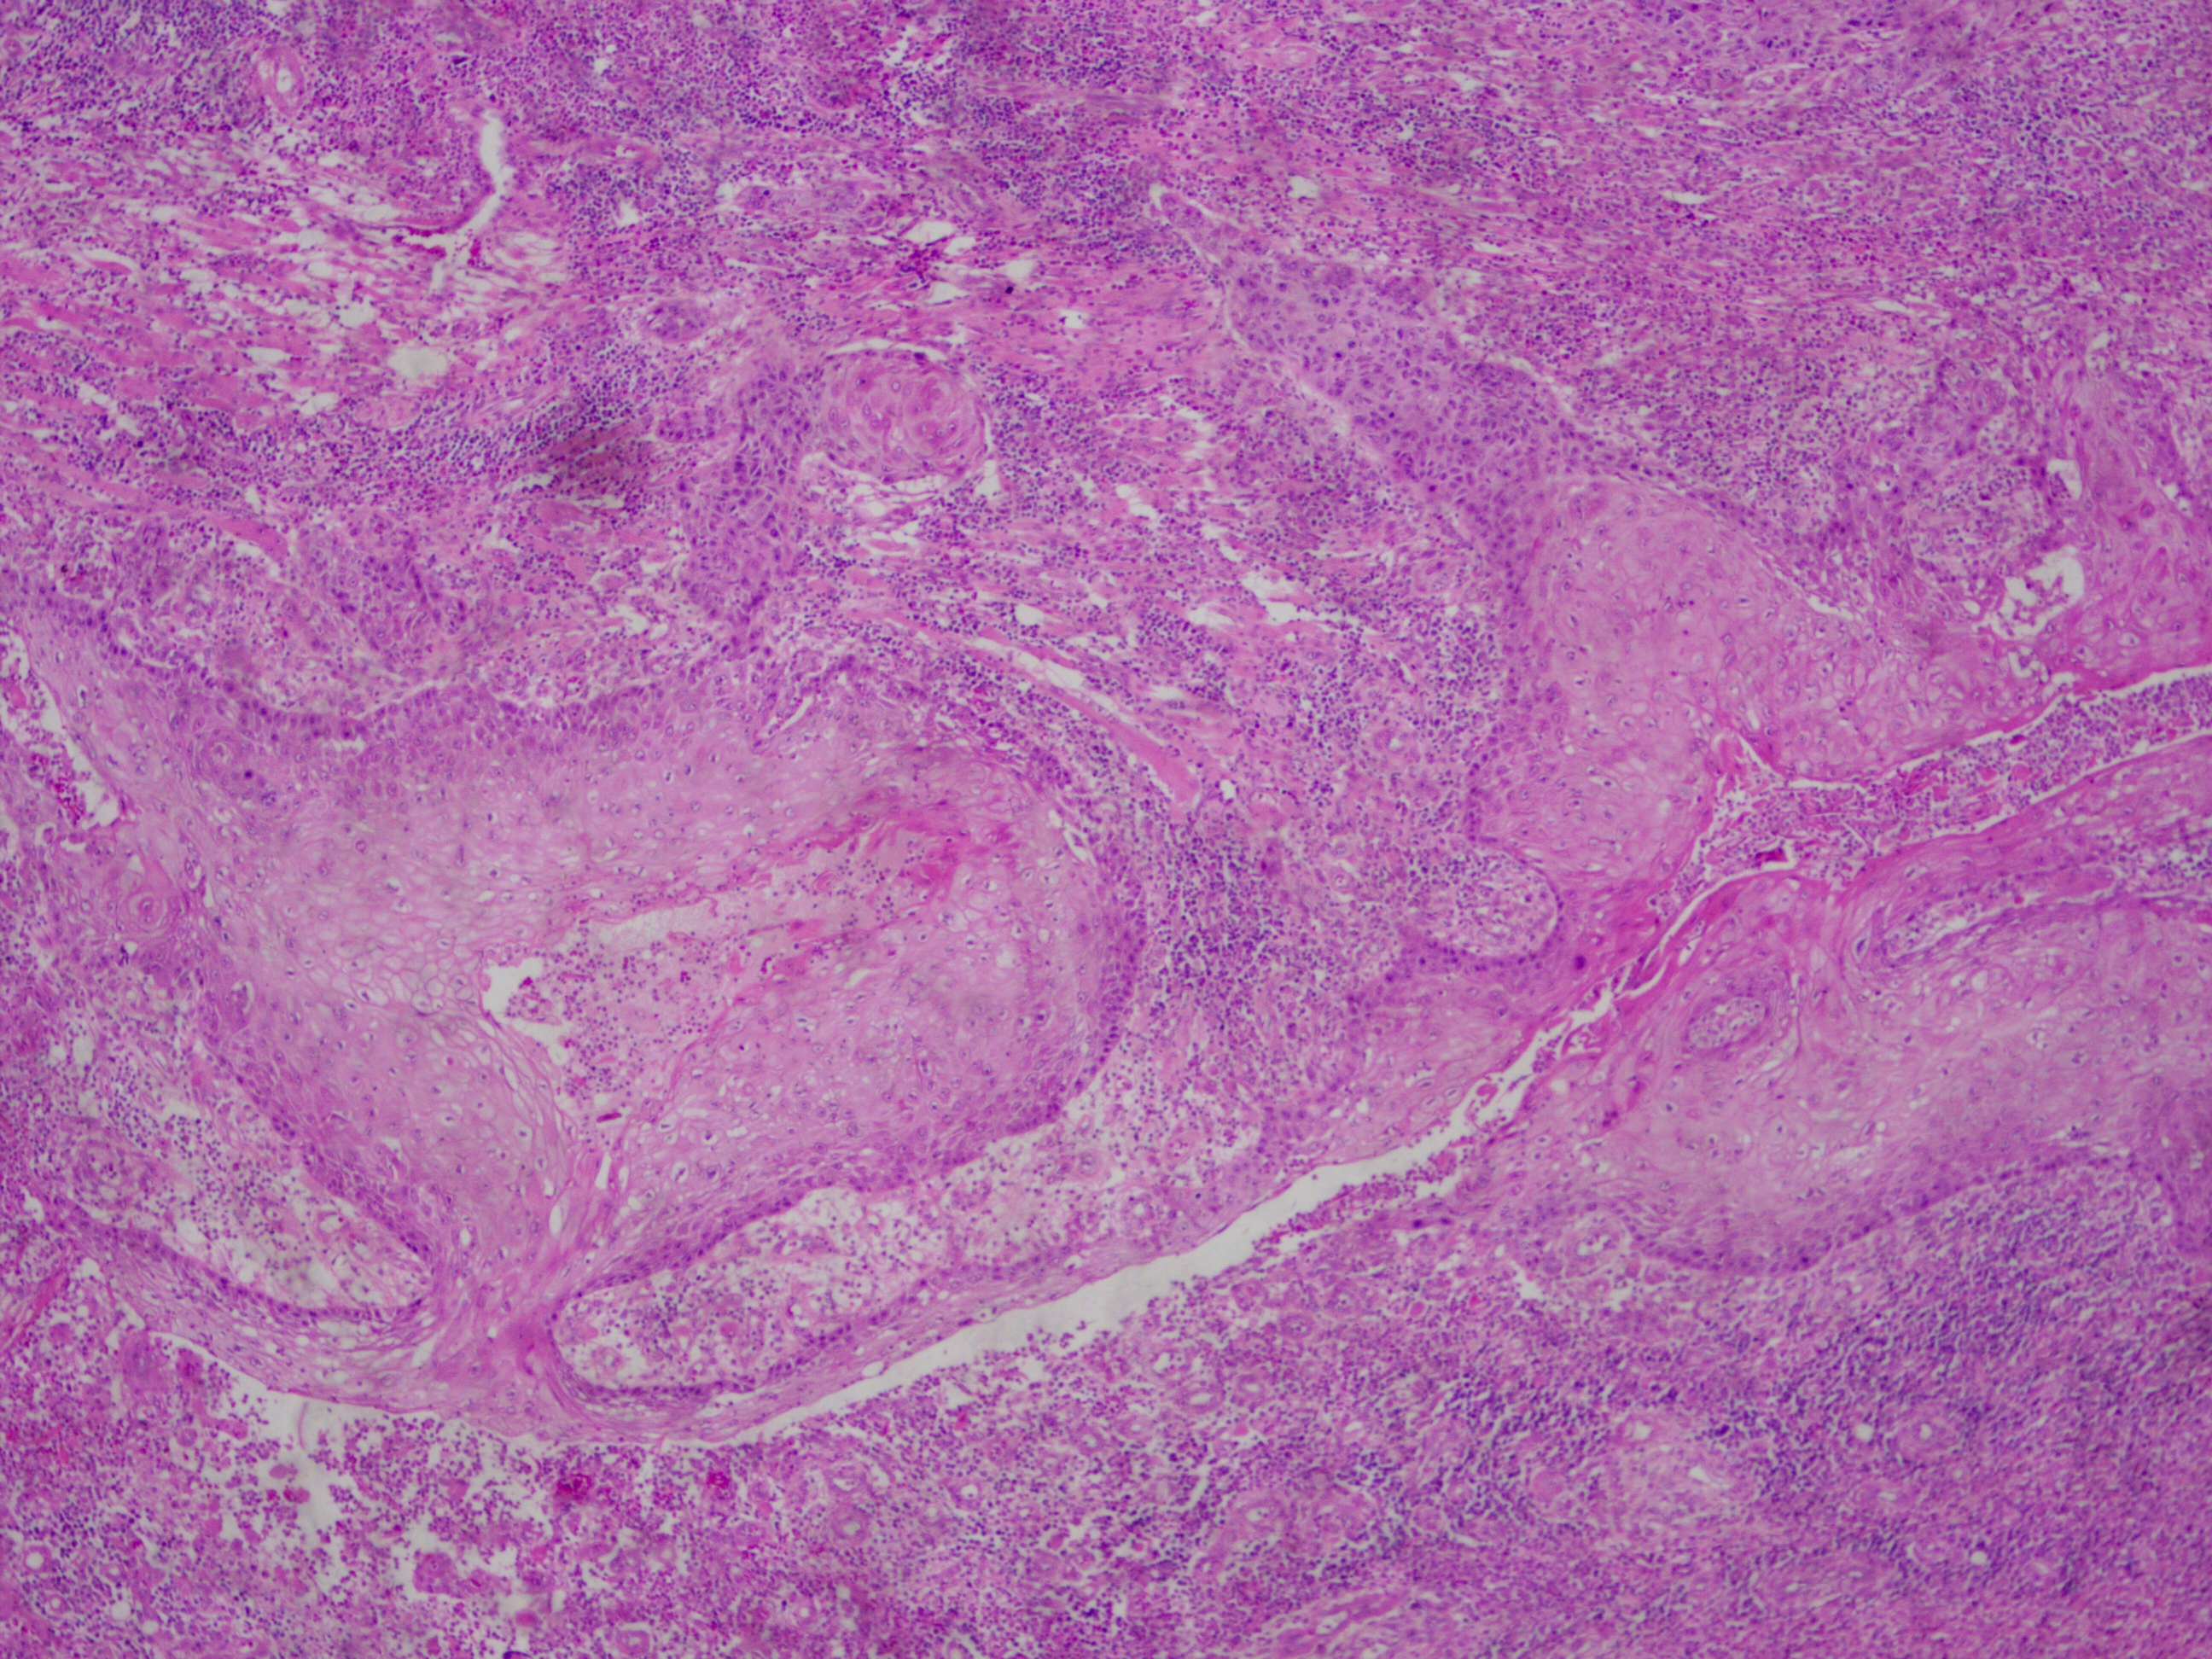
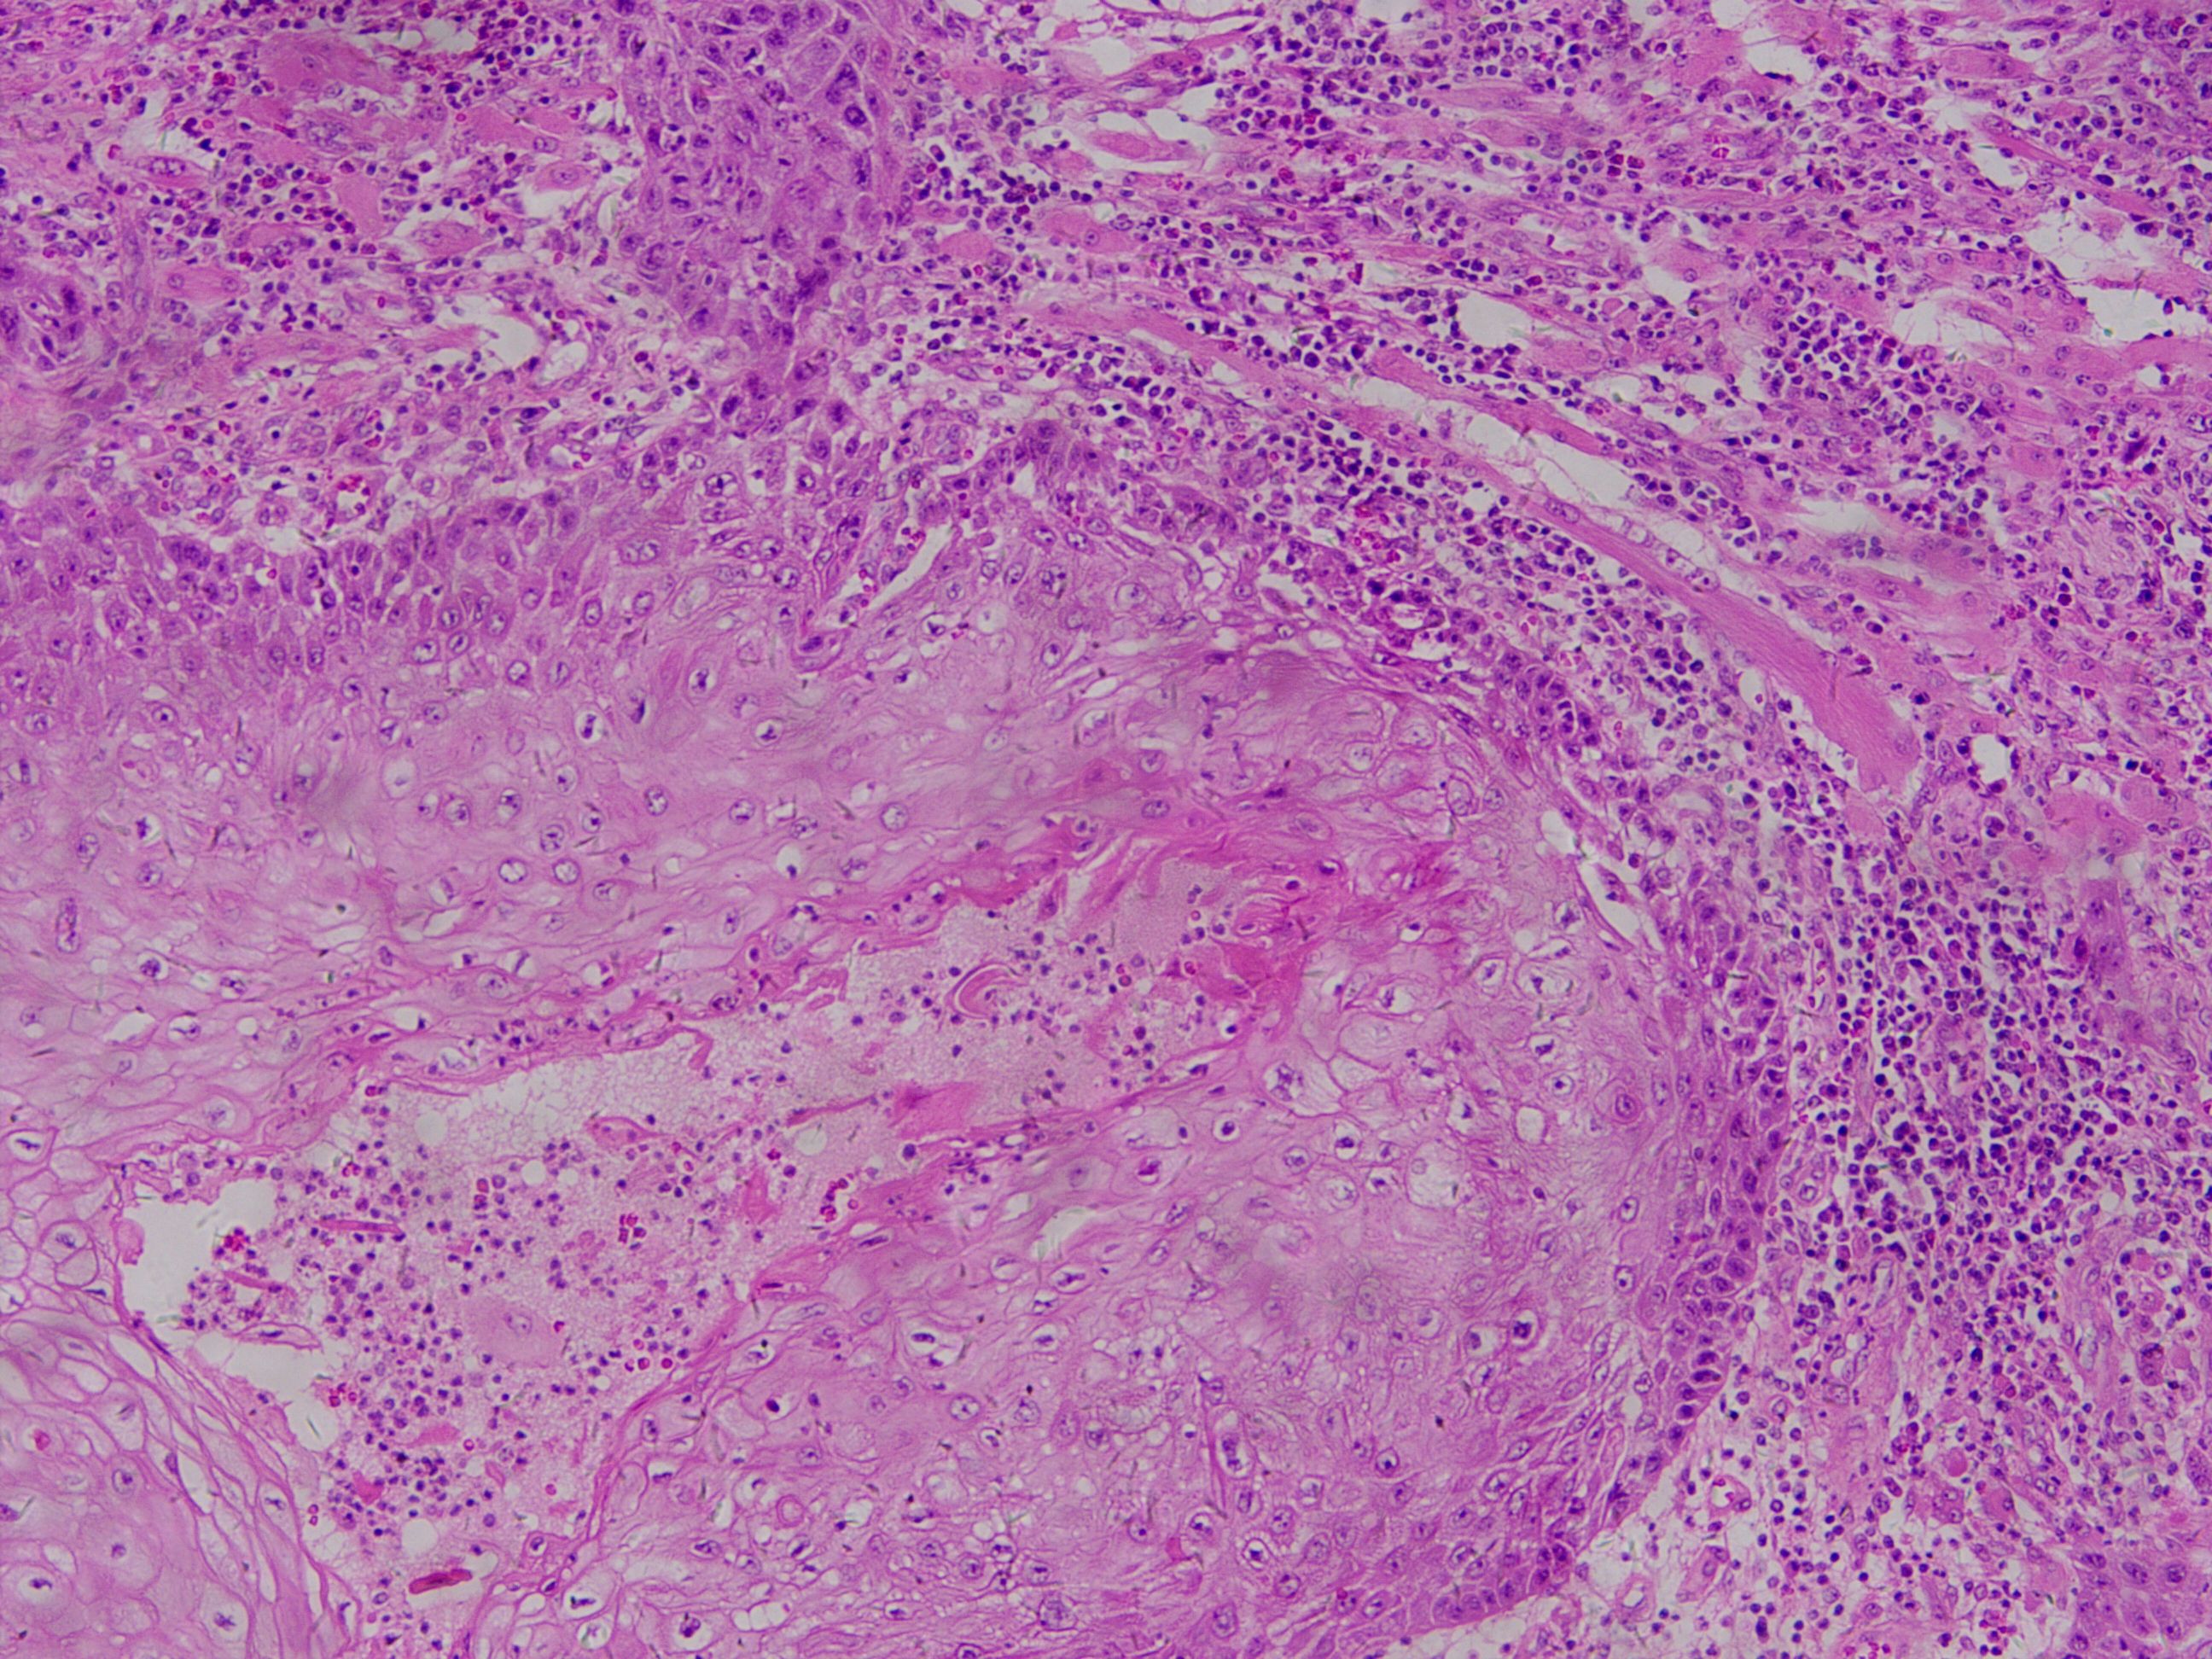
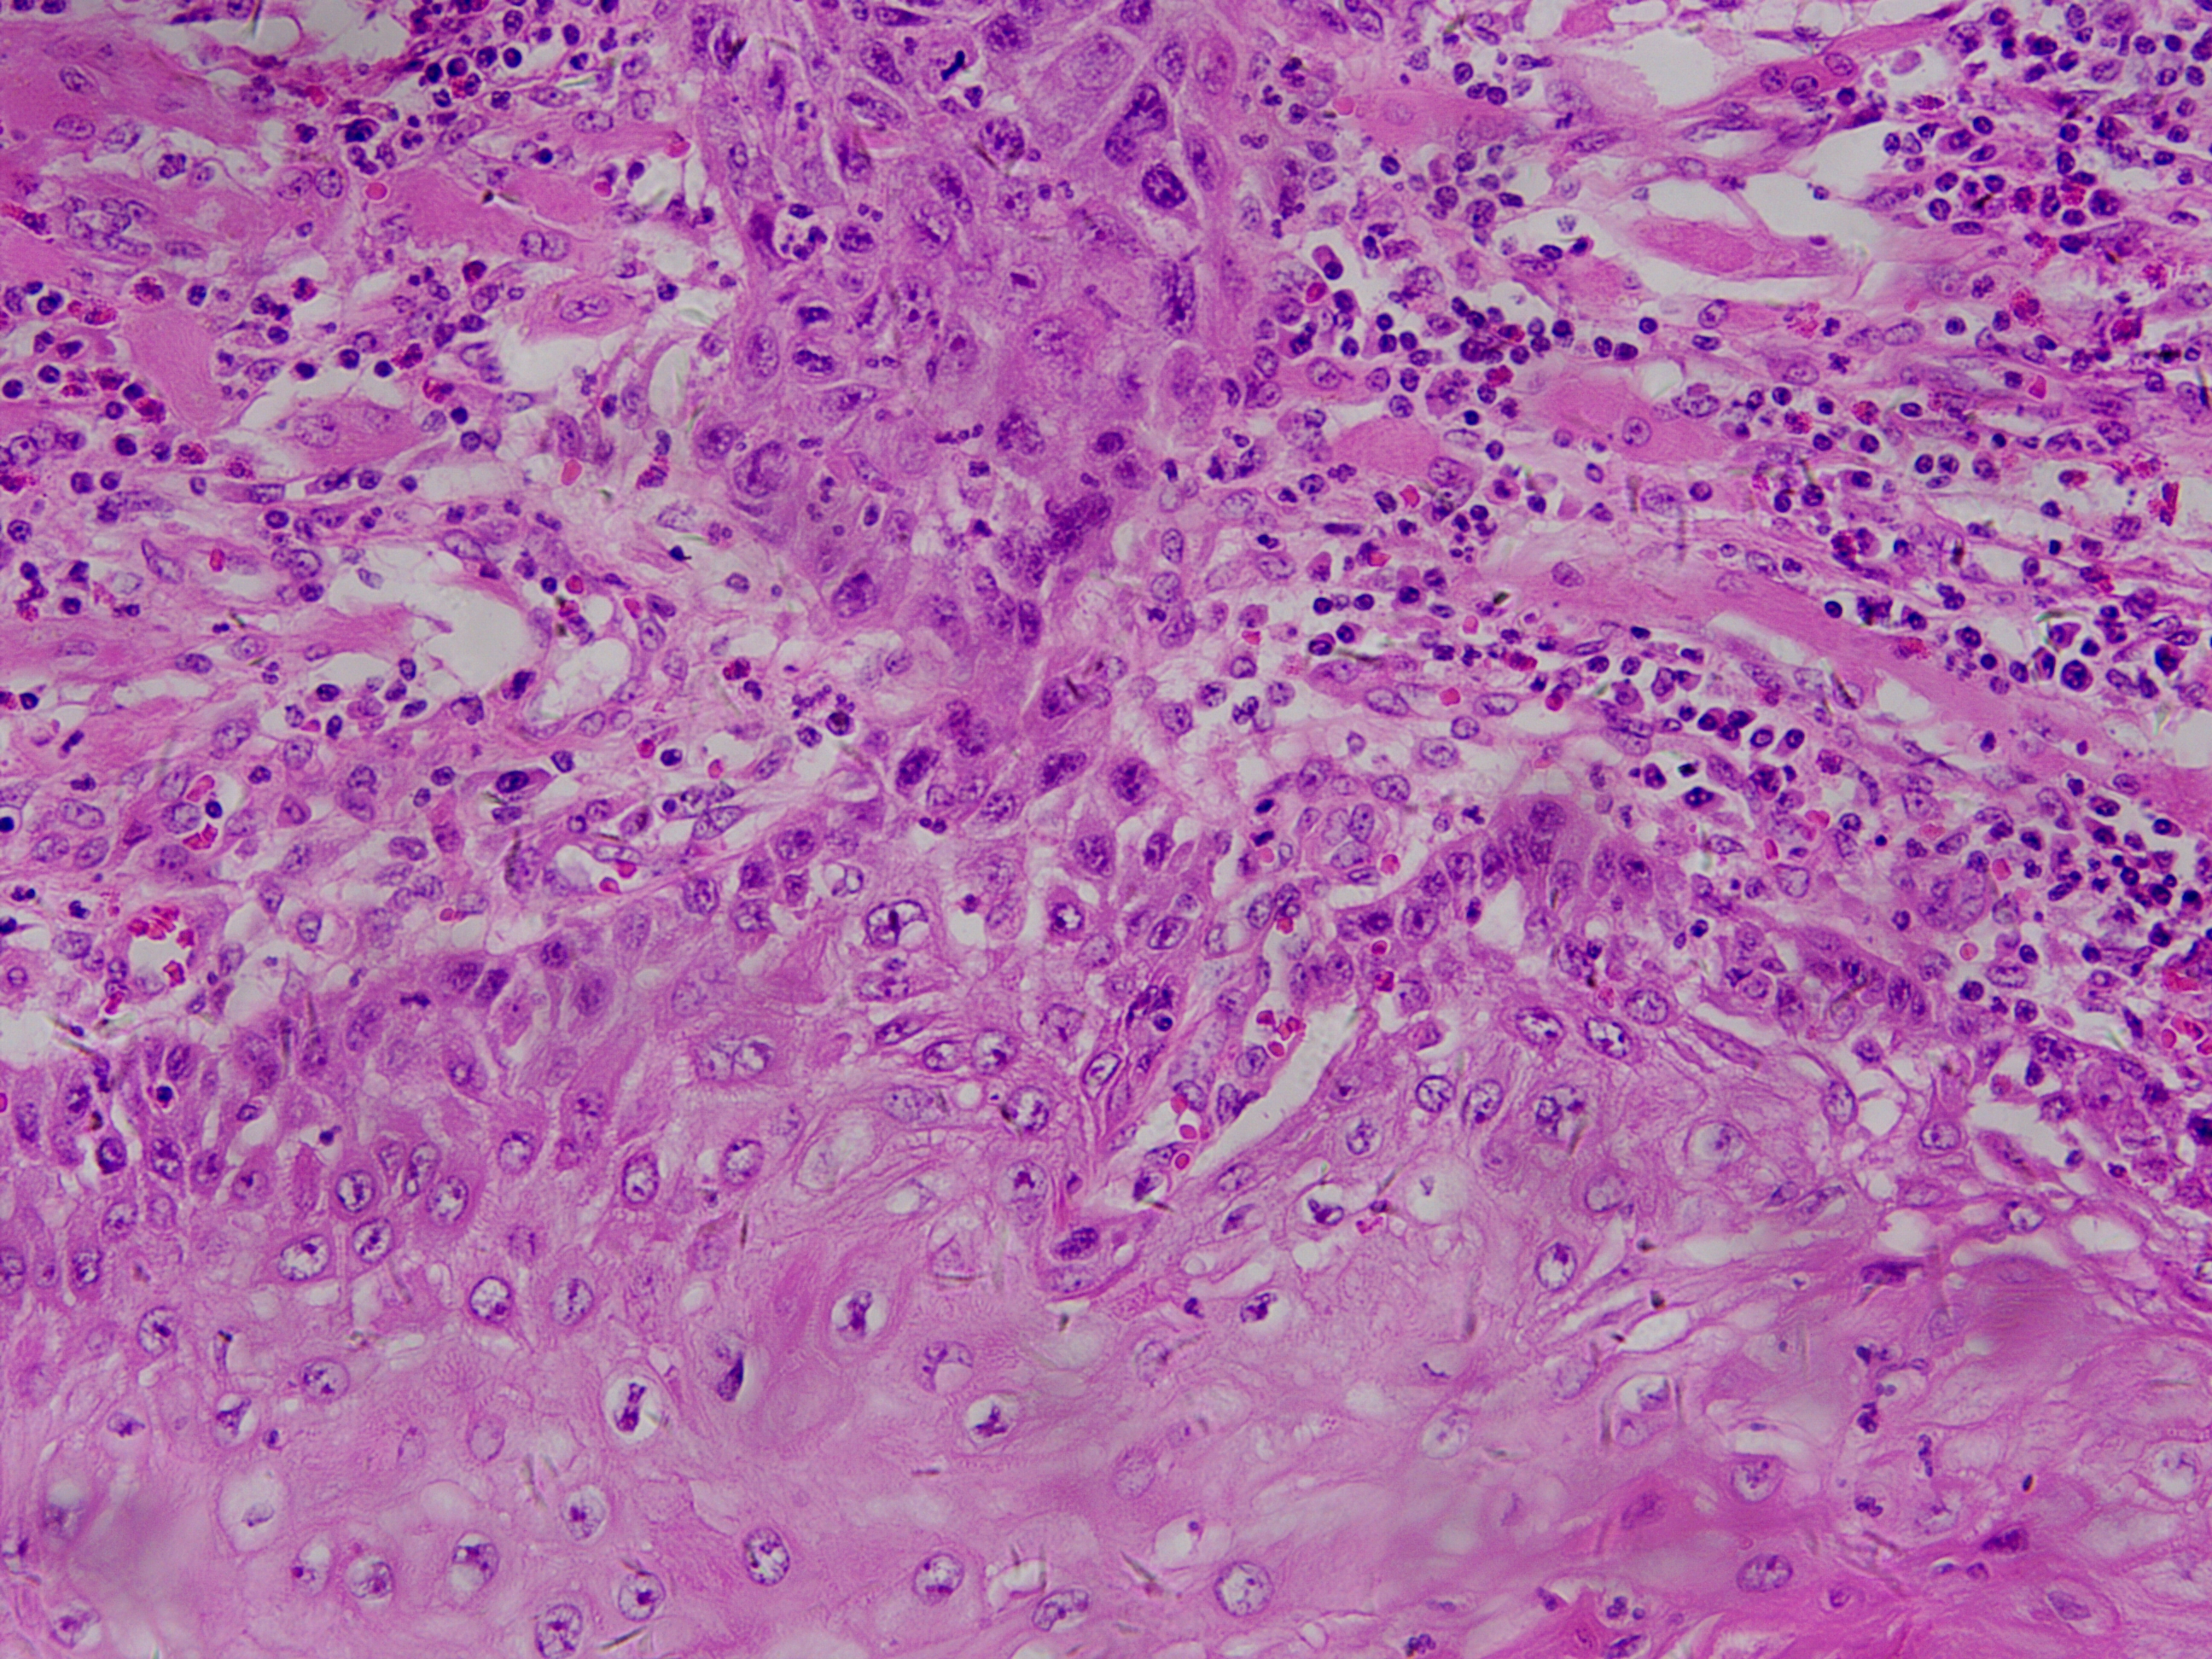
Three microscope photos using 4x, 10x and 20x objectives, in that order: a lesion removed from the tongue, stained with H&E, showing the tumor core.
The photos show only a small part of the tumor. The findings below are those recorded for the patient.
The tumor was diagnosed as oral squamous cell carcinoma, well differentiated. The patient's record lists vascular invasion and perineural invasion. The record does not list regional lymph node metastasis. The surgical margin was negative.